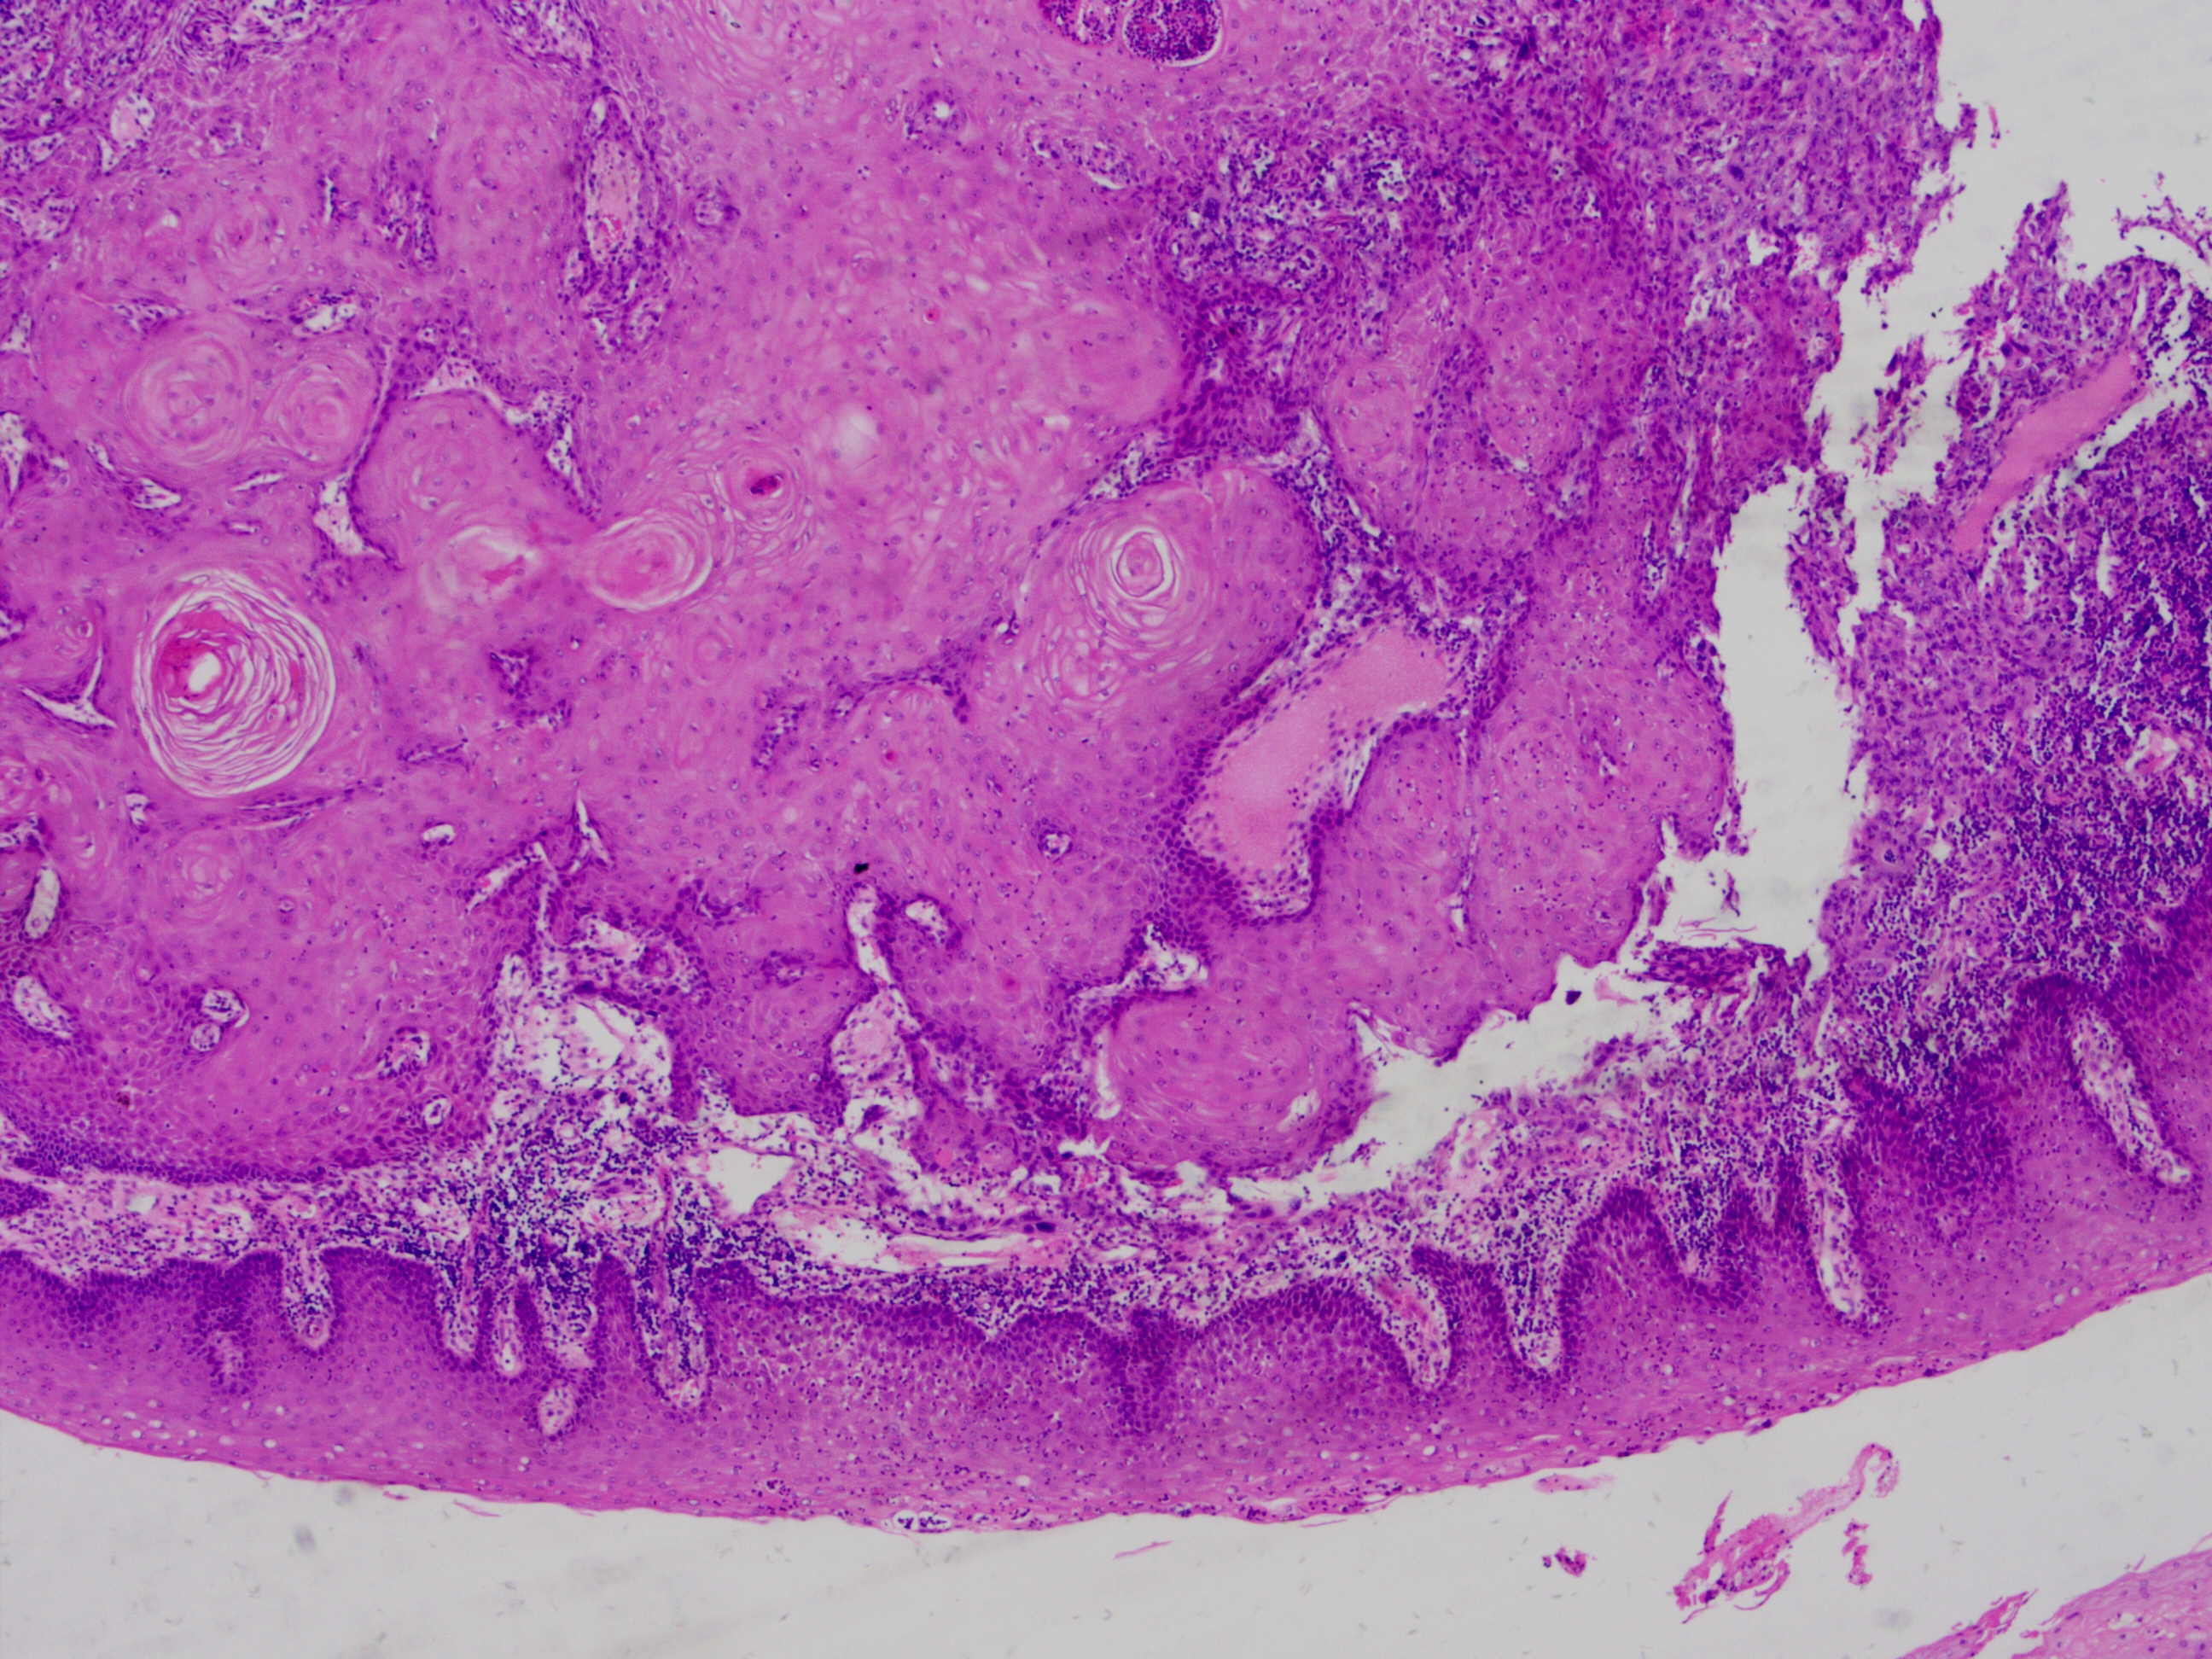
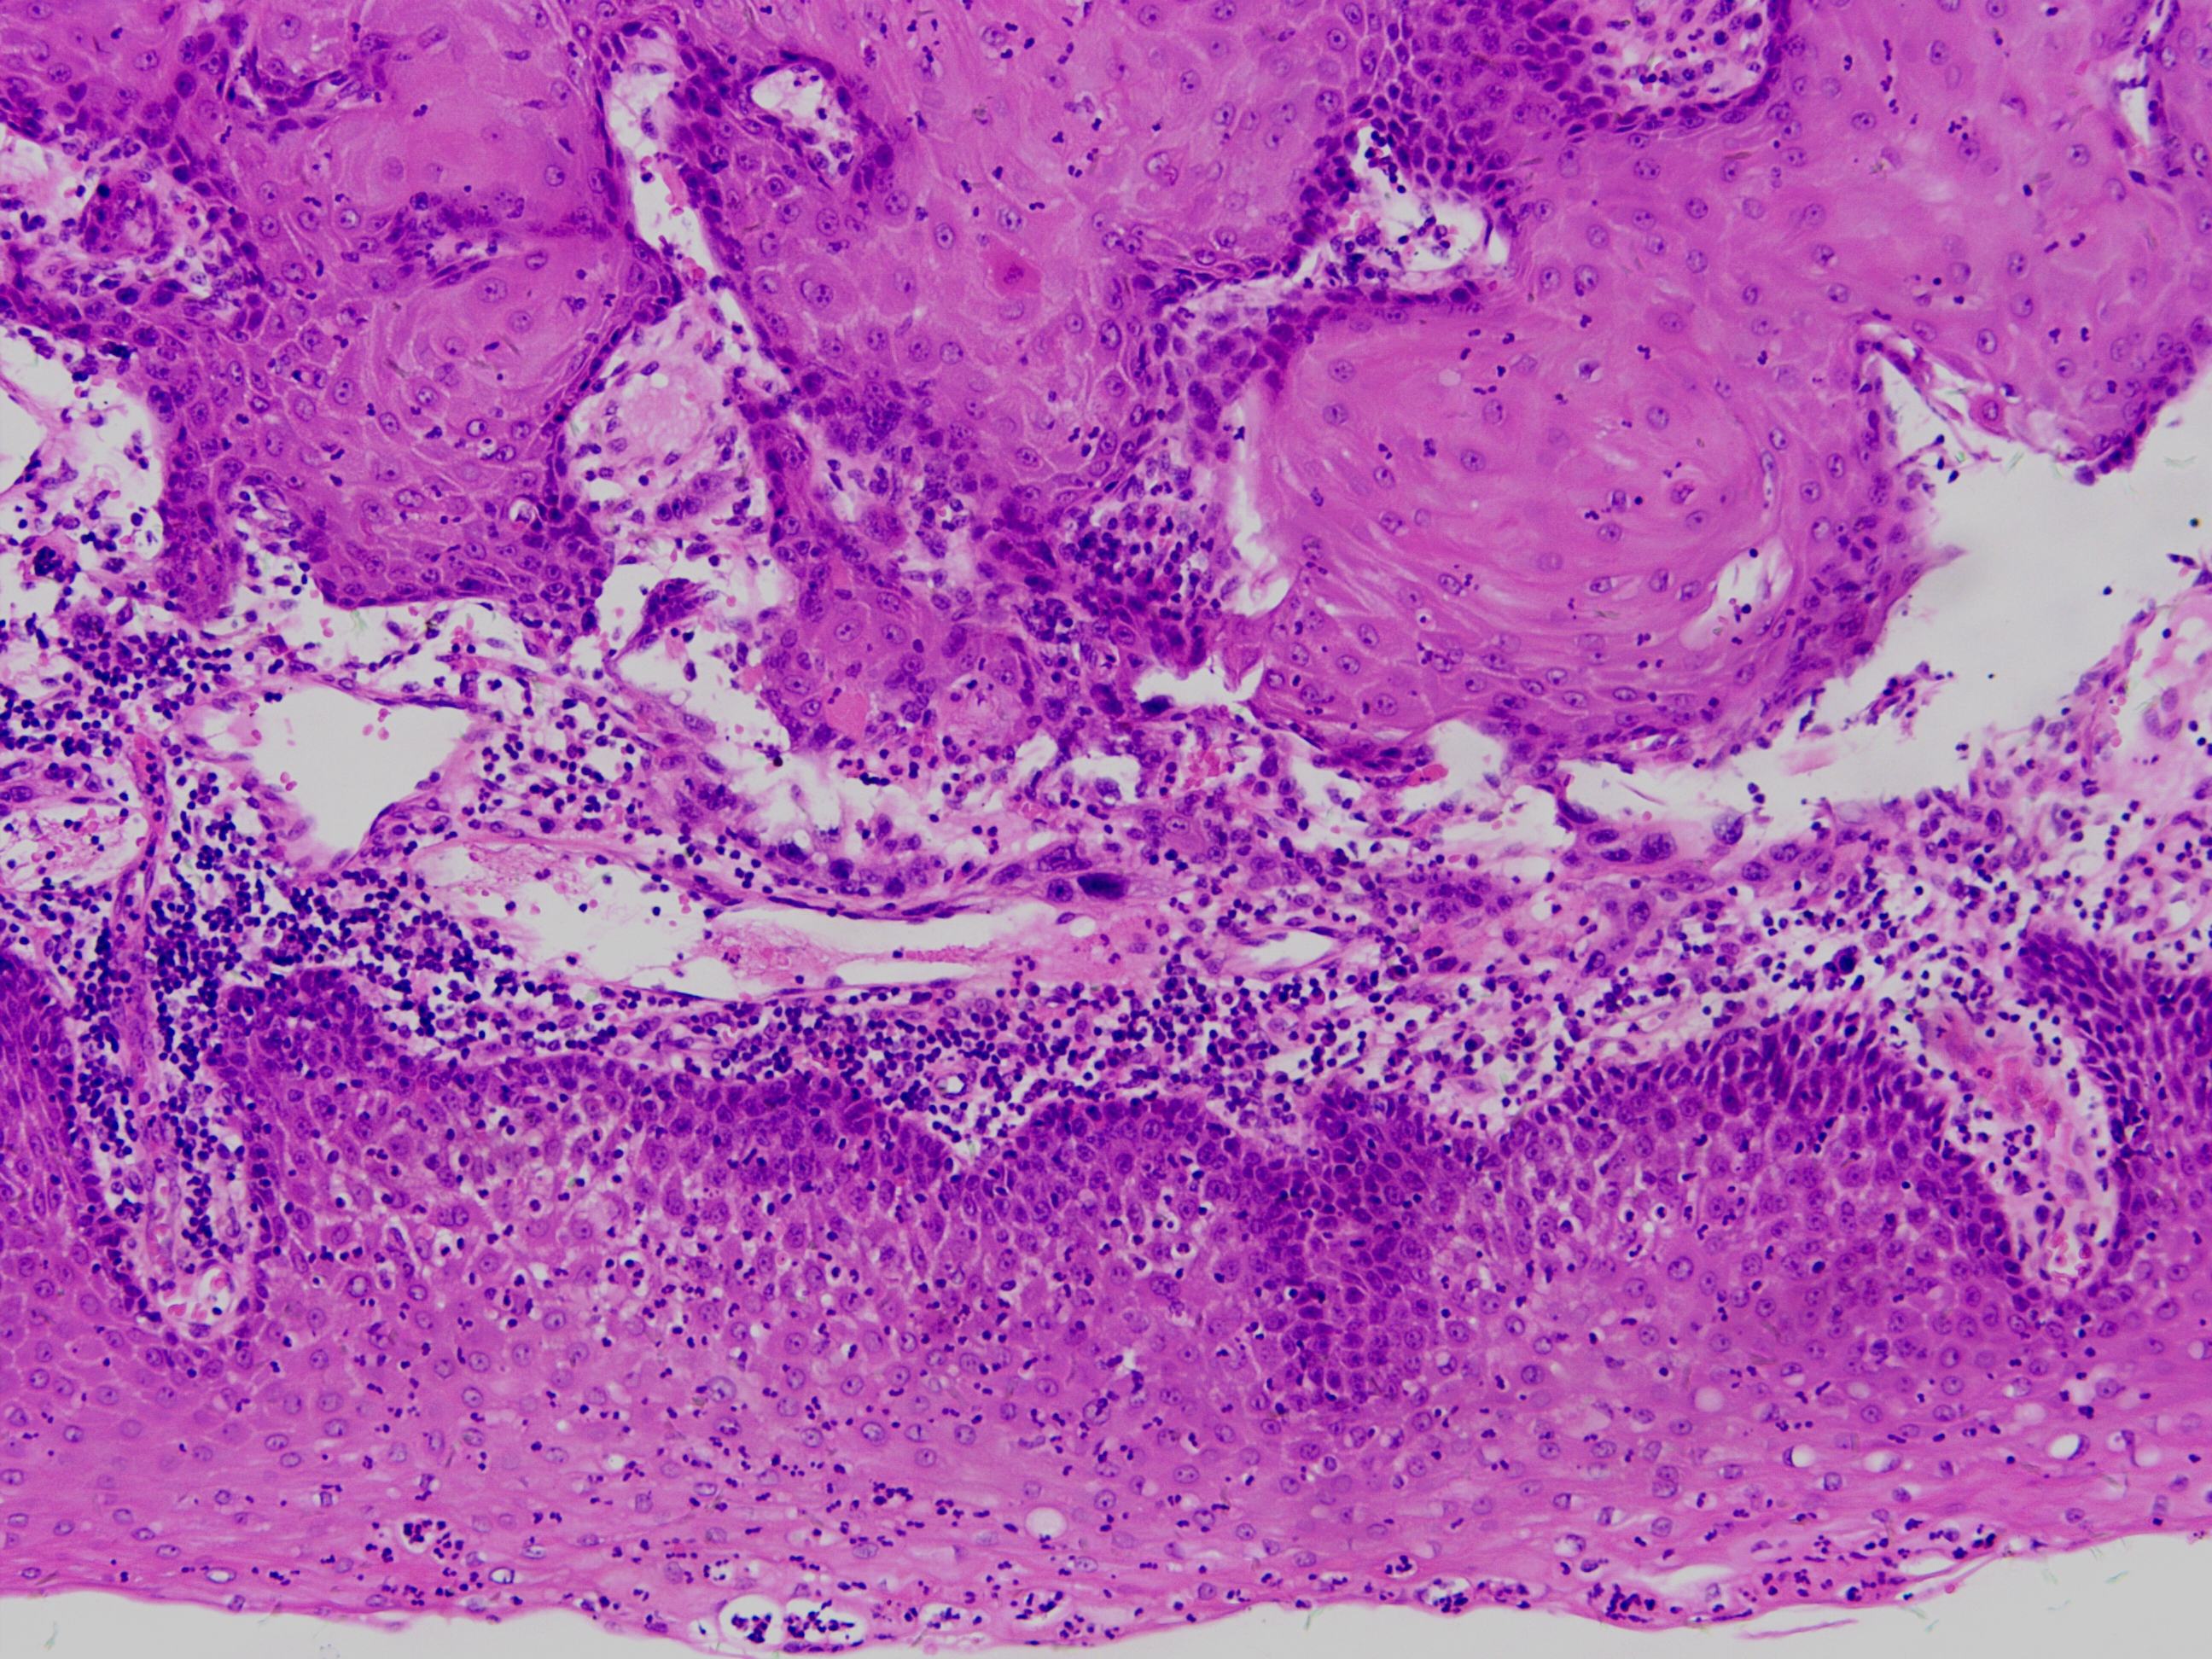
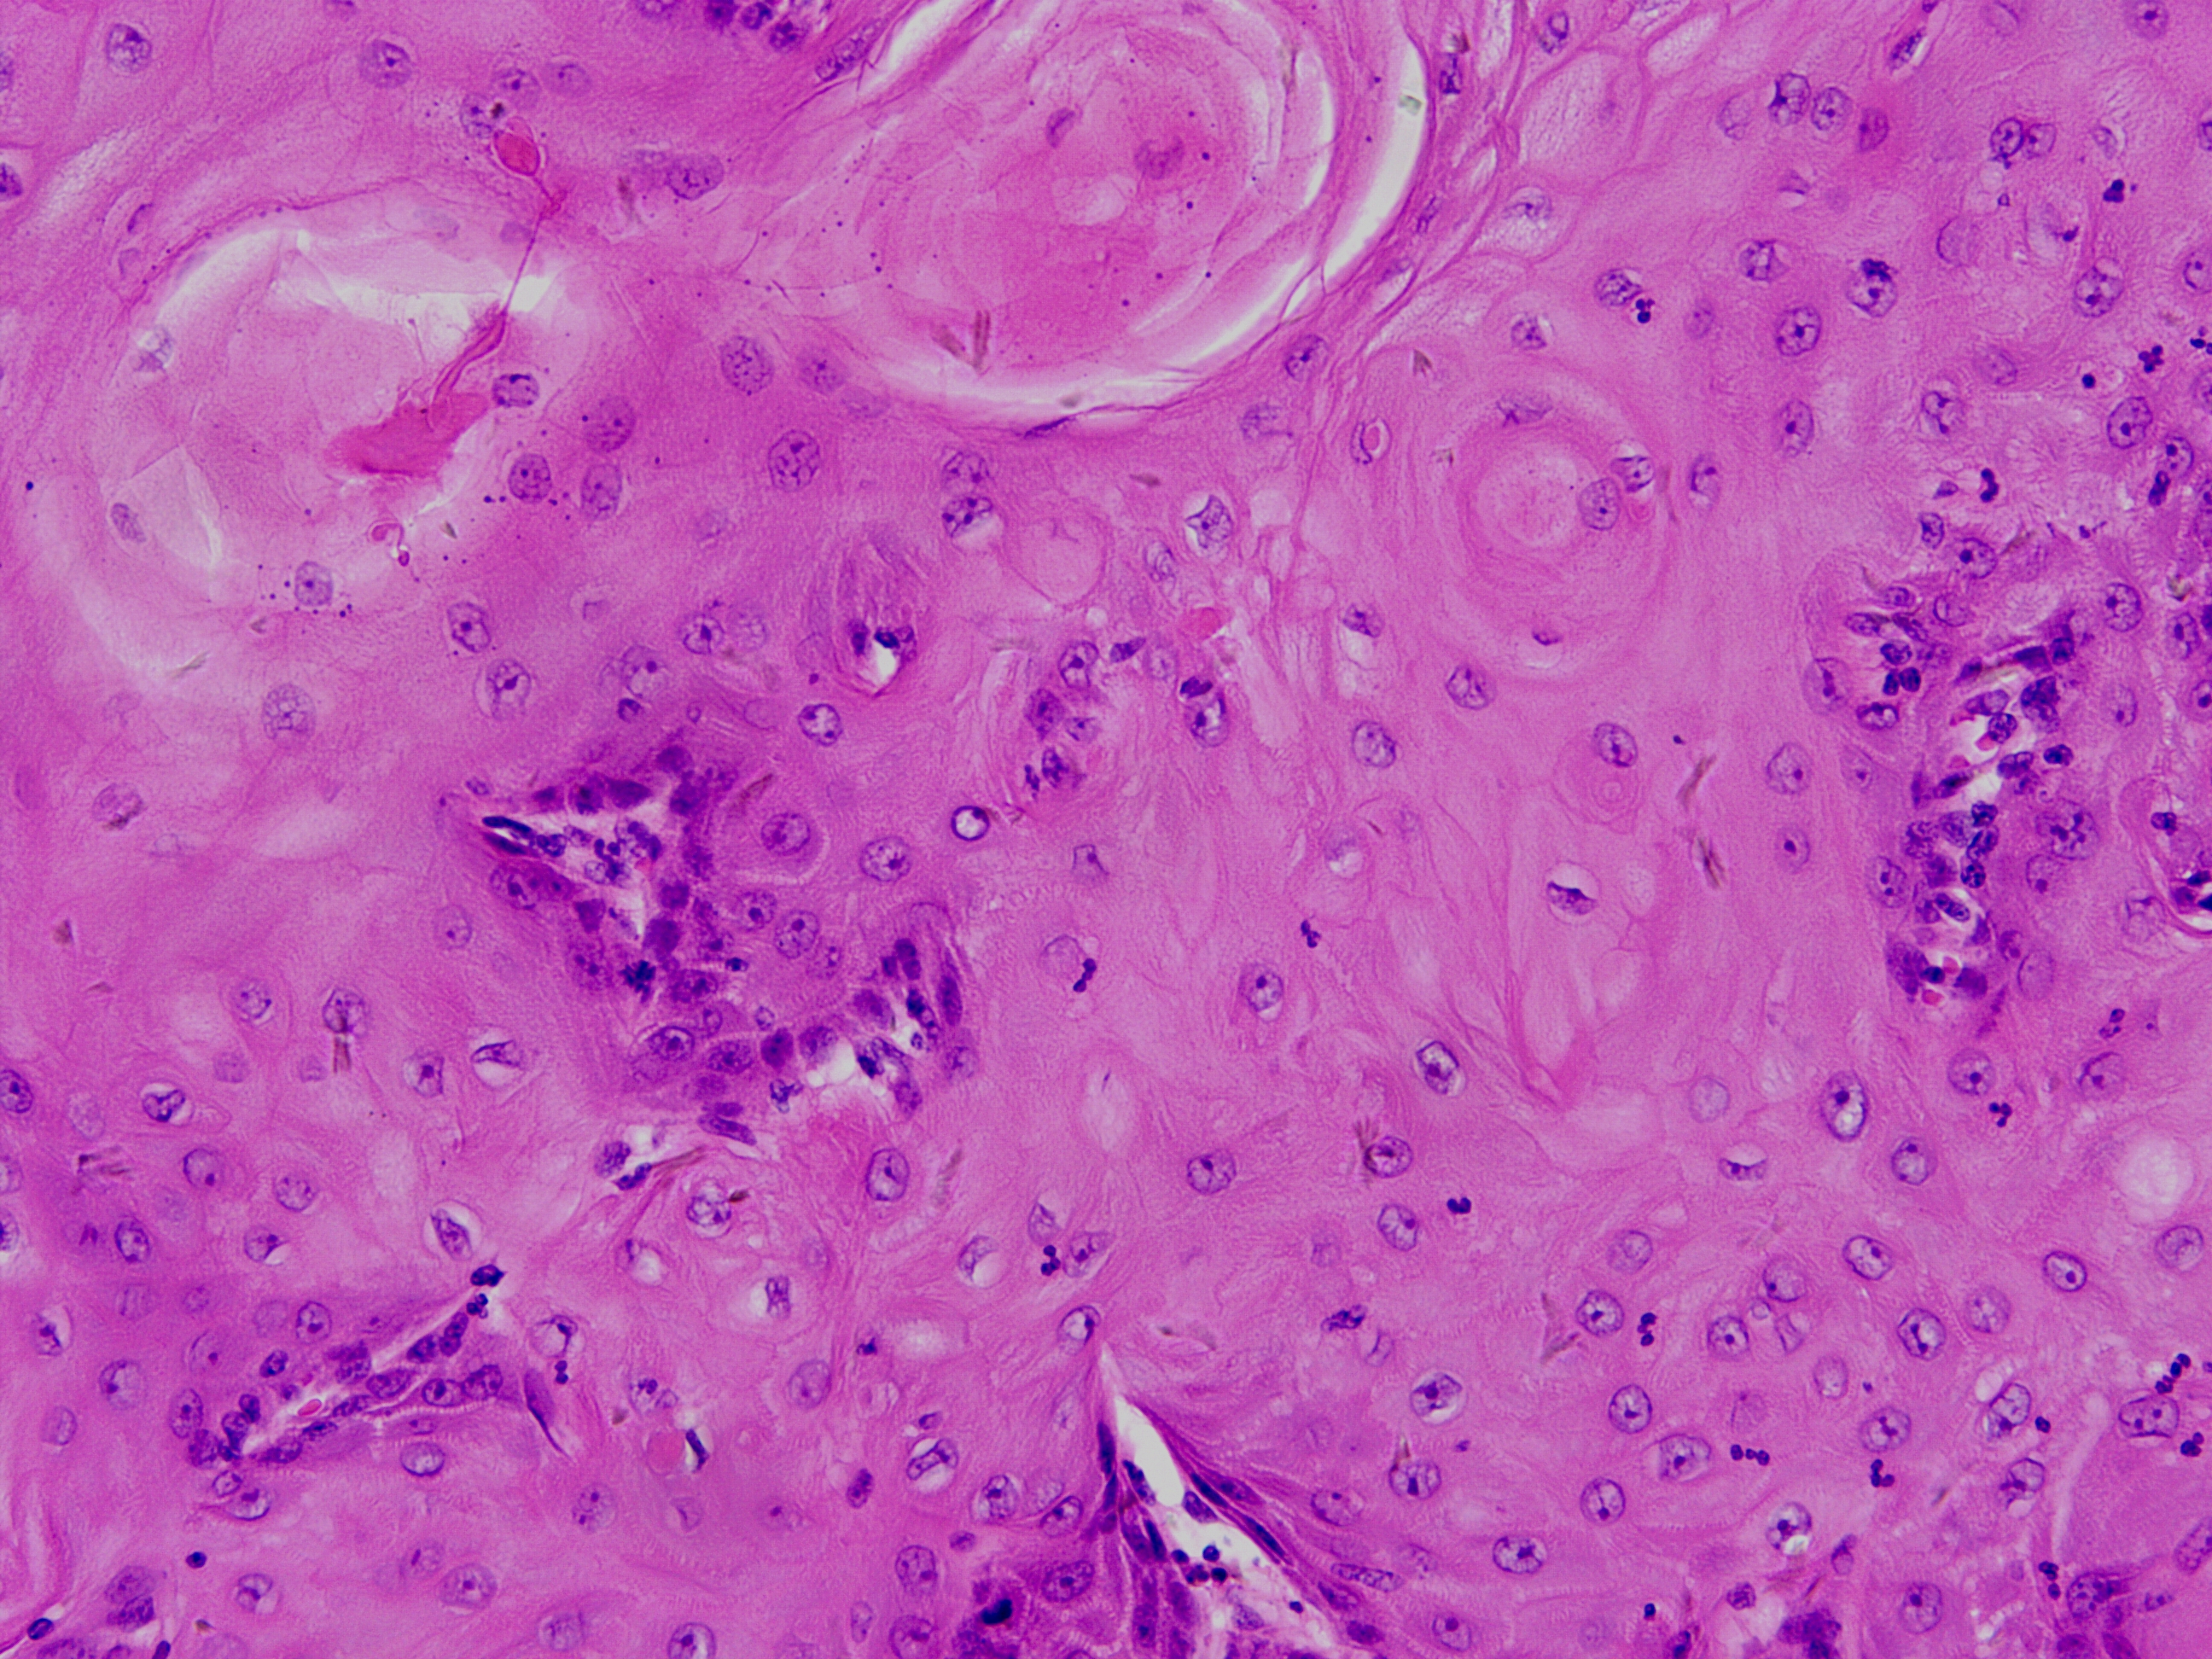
Histology of a lesion of the gingiva or jaw (H&E). The pathologist photographed the tumor.
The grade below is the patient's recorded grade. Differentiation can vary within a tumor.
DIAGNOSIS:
Moderately differentiated squamous cell carcinoma (G2).